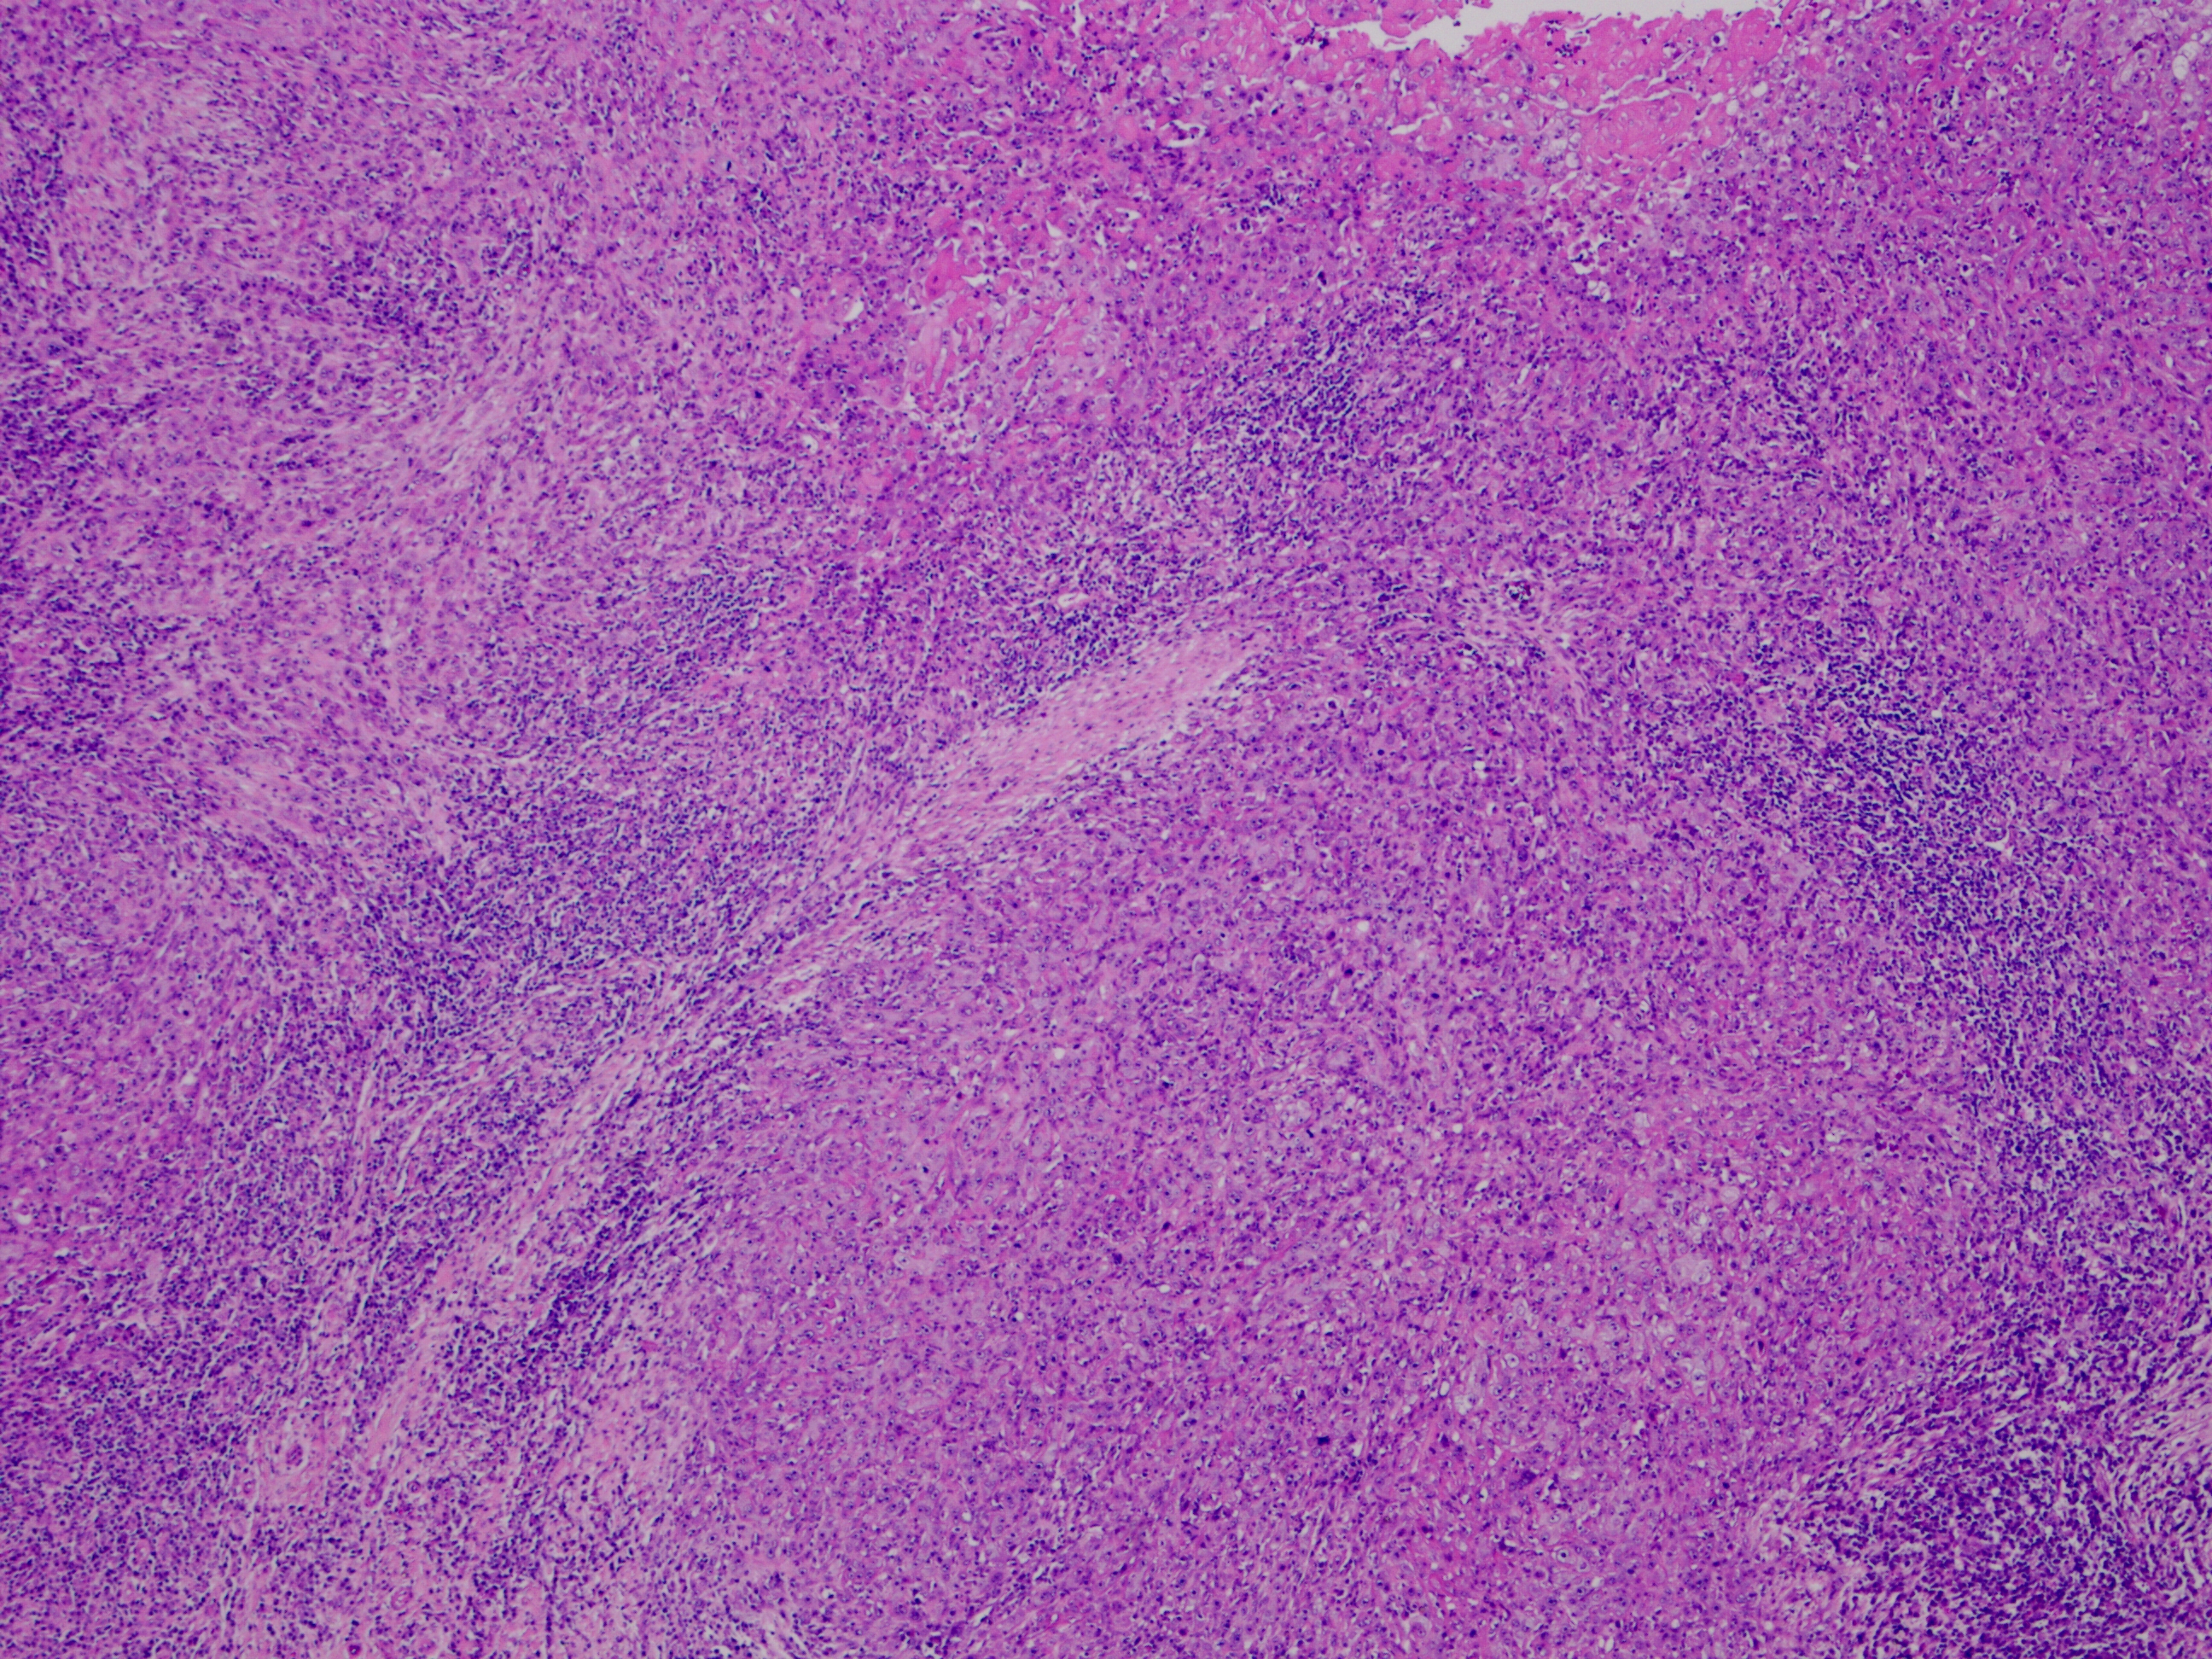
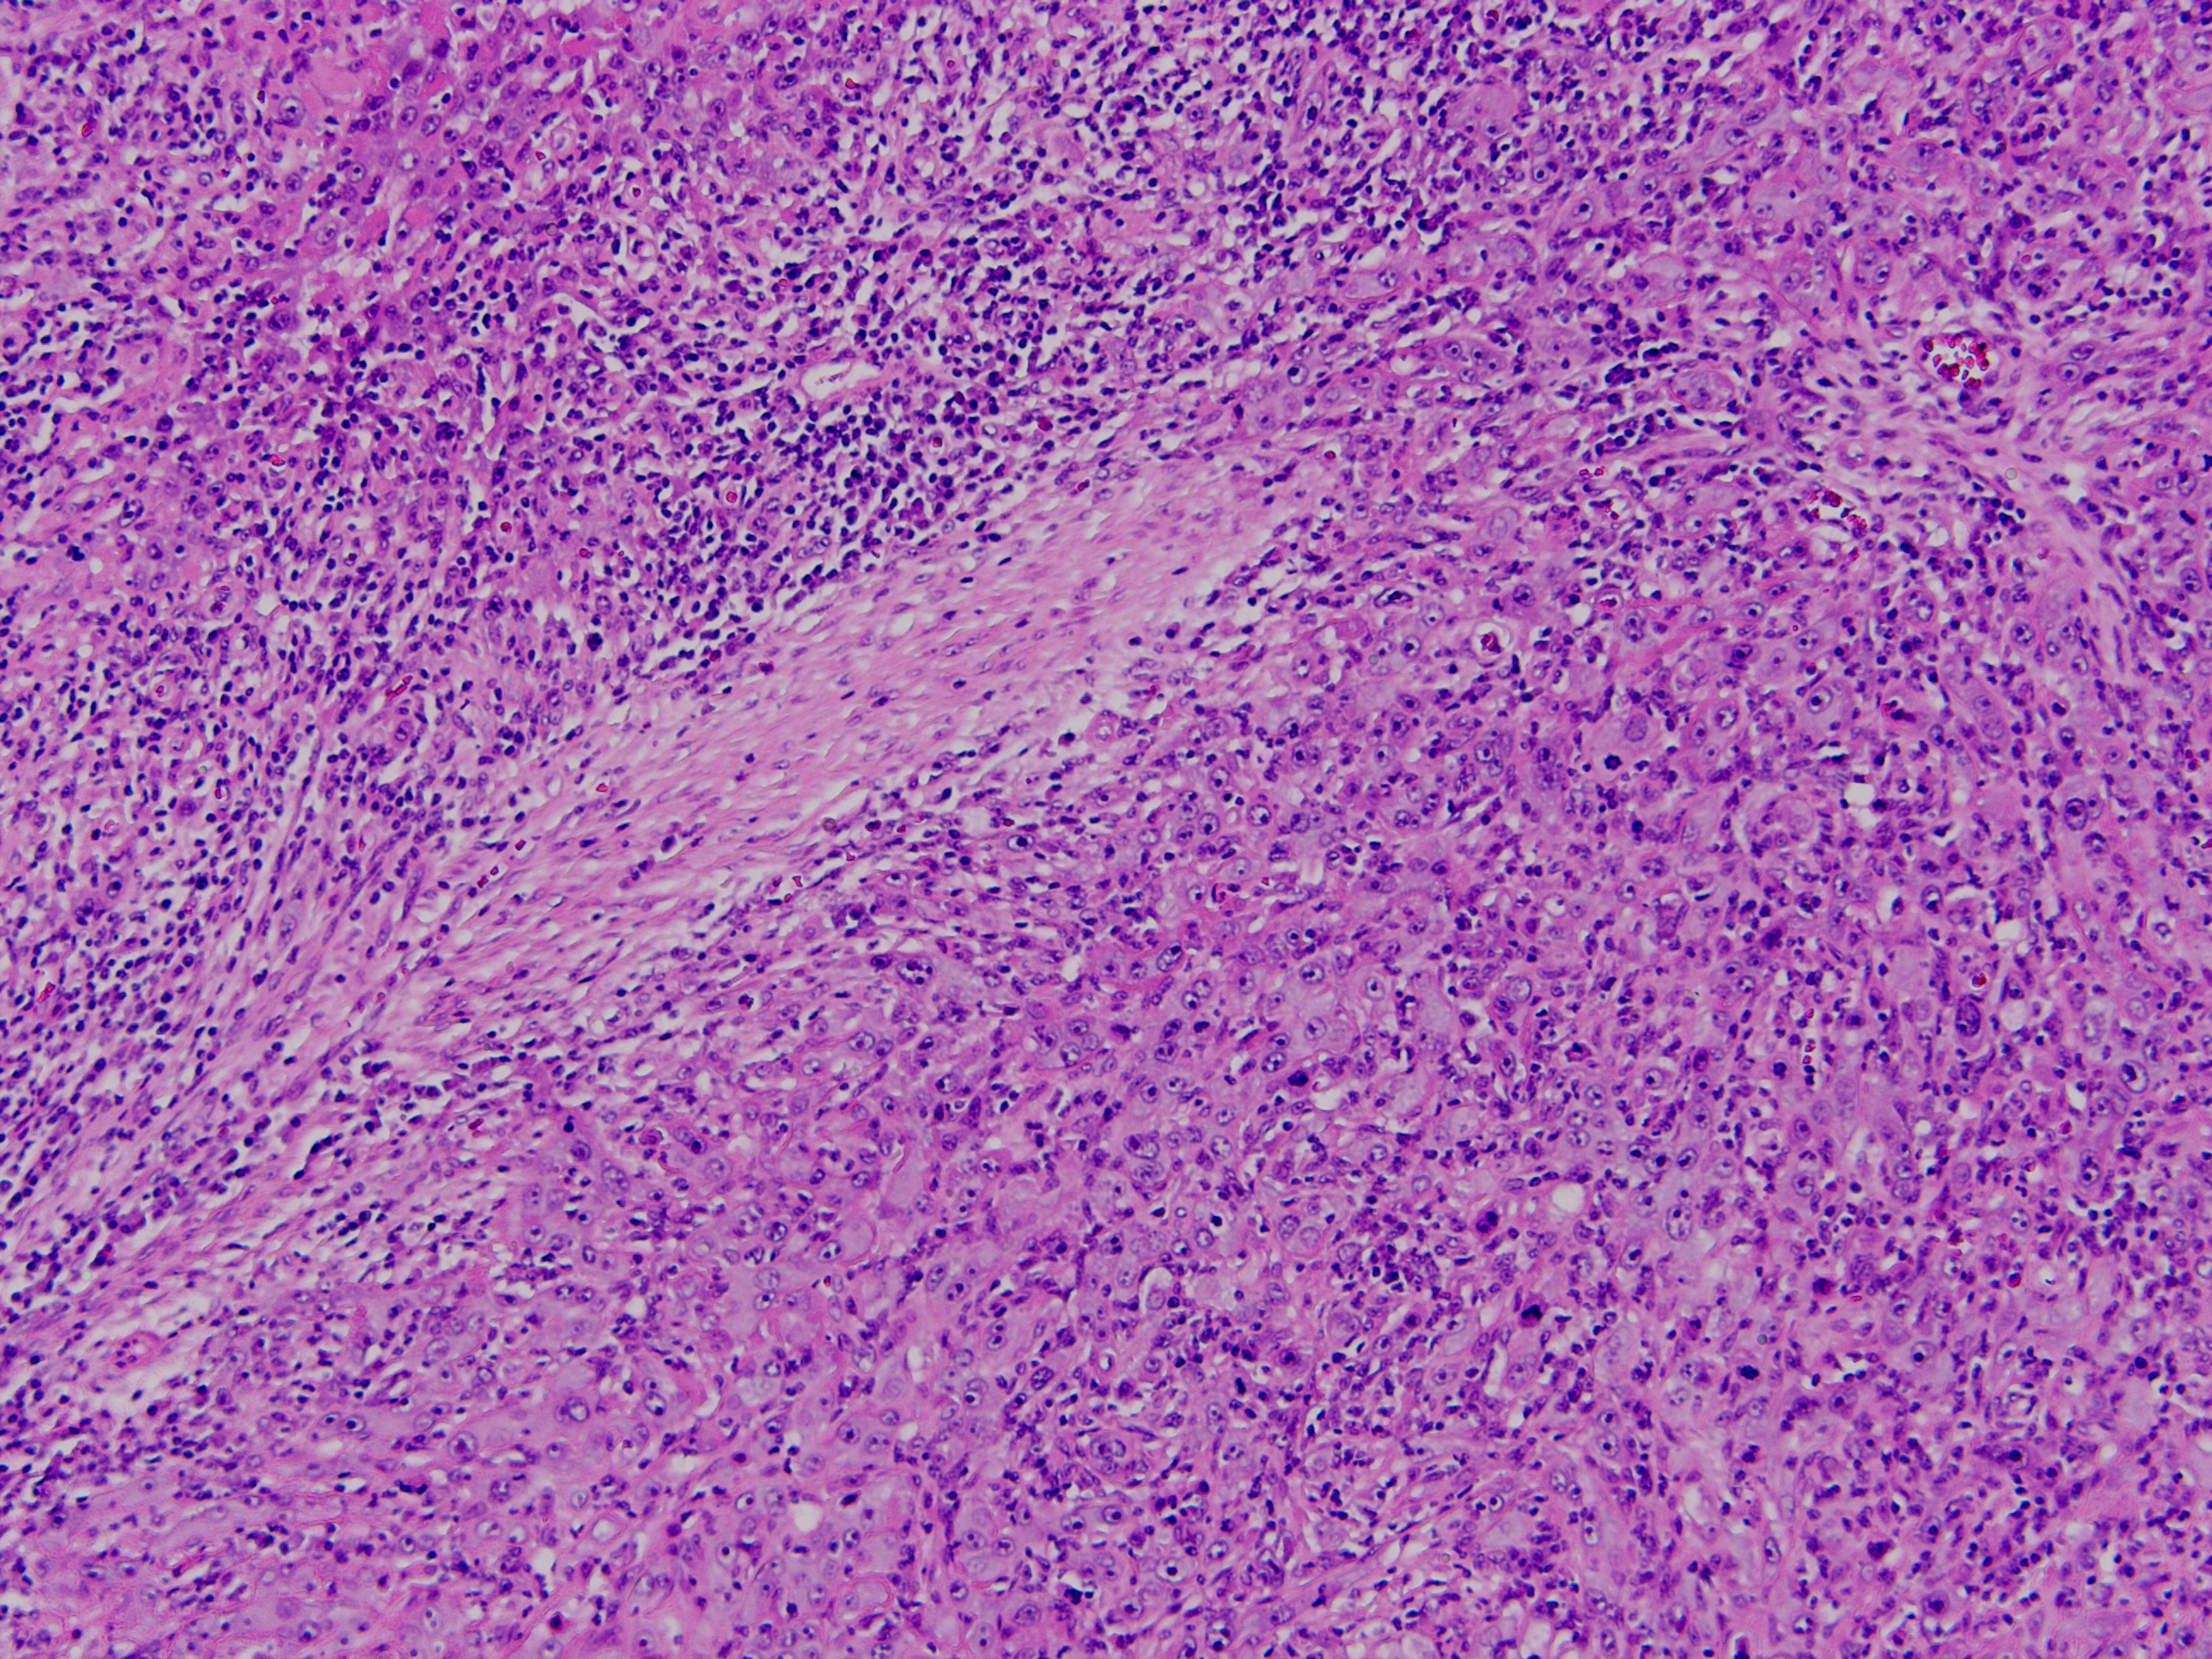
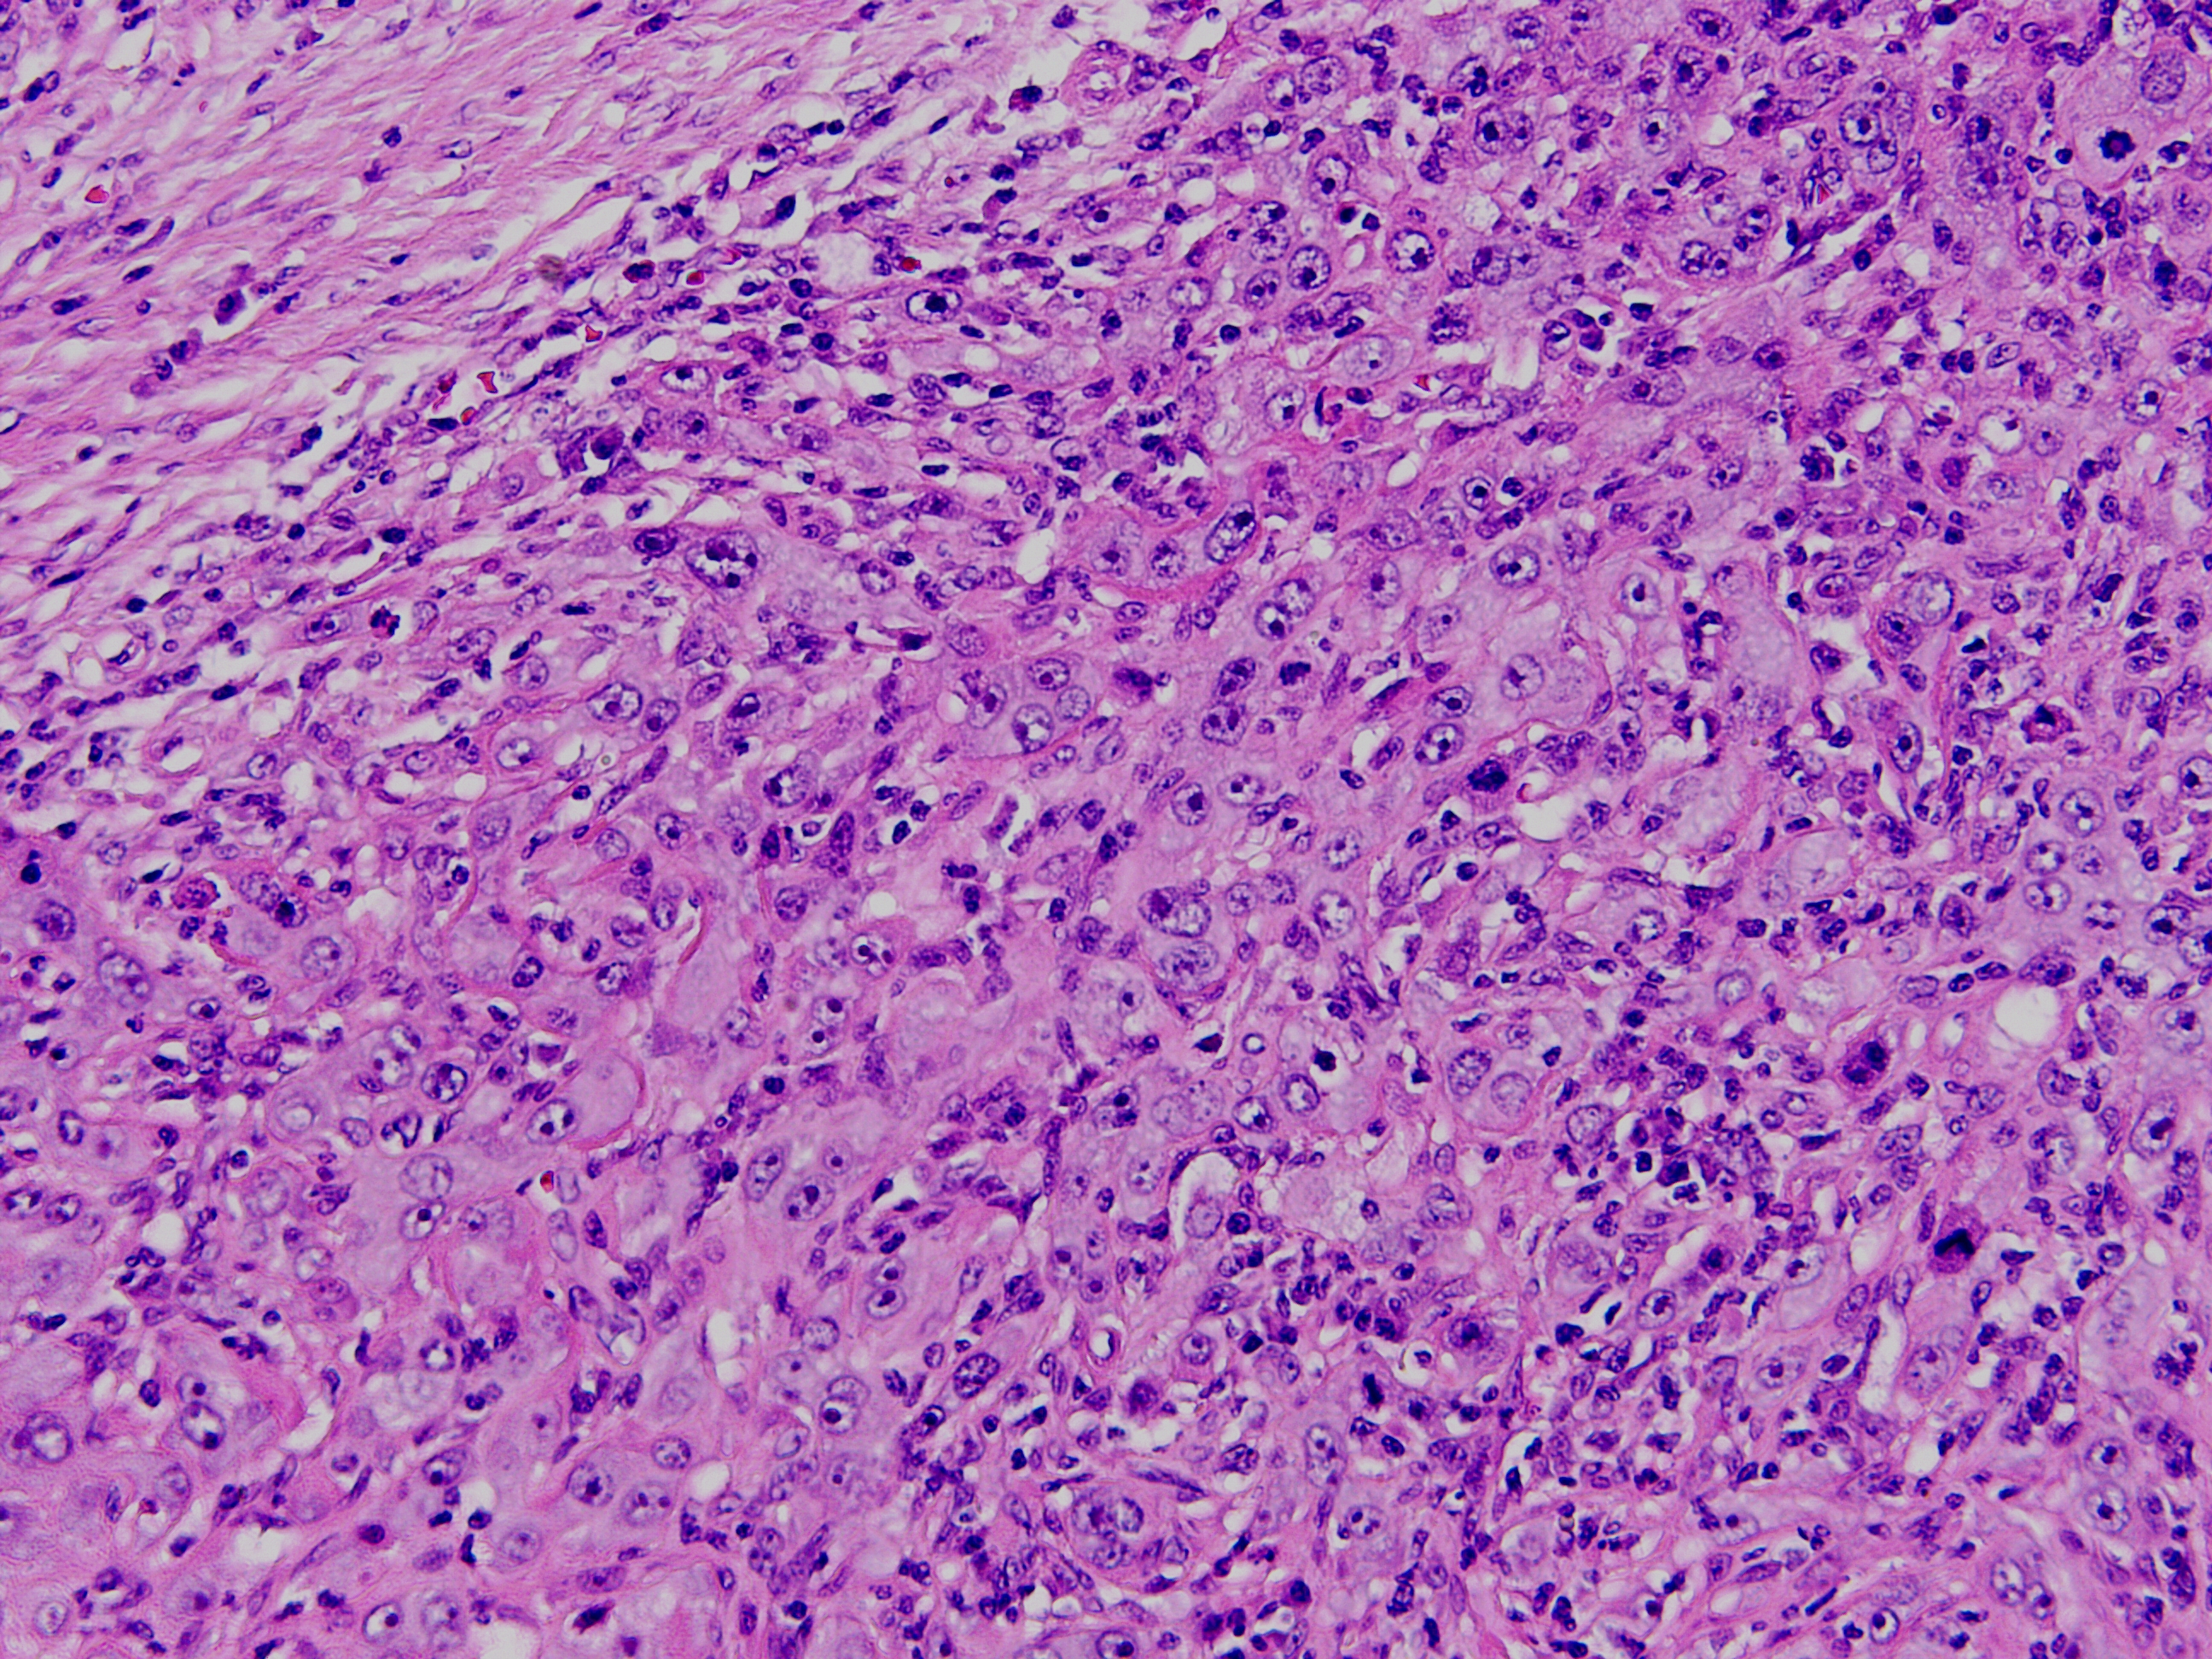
H&E-stained tissue from a patient who had surgery for a lesion of the buccal mucosa. The photos show the central part of the tumor using 4x, 10x and 20x objectives, in that order.
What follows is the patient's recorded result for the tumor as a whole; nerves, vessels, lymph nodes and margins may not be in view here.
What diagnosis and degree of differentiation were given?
Poorly differentiated squamous cell carcinoma (G3).
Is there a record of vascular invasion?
No.
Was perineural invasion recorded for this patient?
No, none was recorded.
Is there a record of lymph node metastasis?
Yes, this was recorded.
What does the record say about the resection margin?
Clear of tumor.